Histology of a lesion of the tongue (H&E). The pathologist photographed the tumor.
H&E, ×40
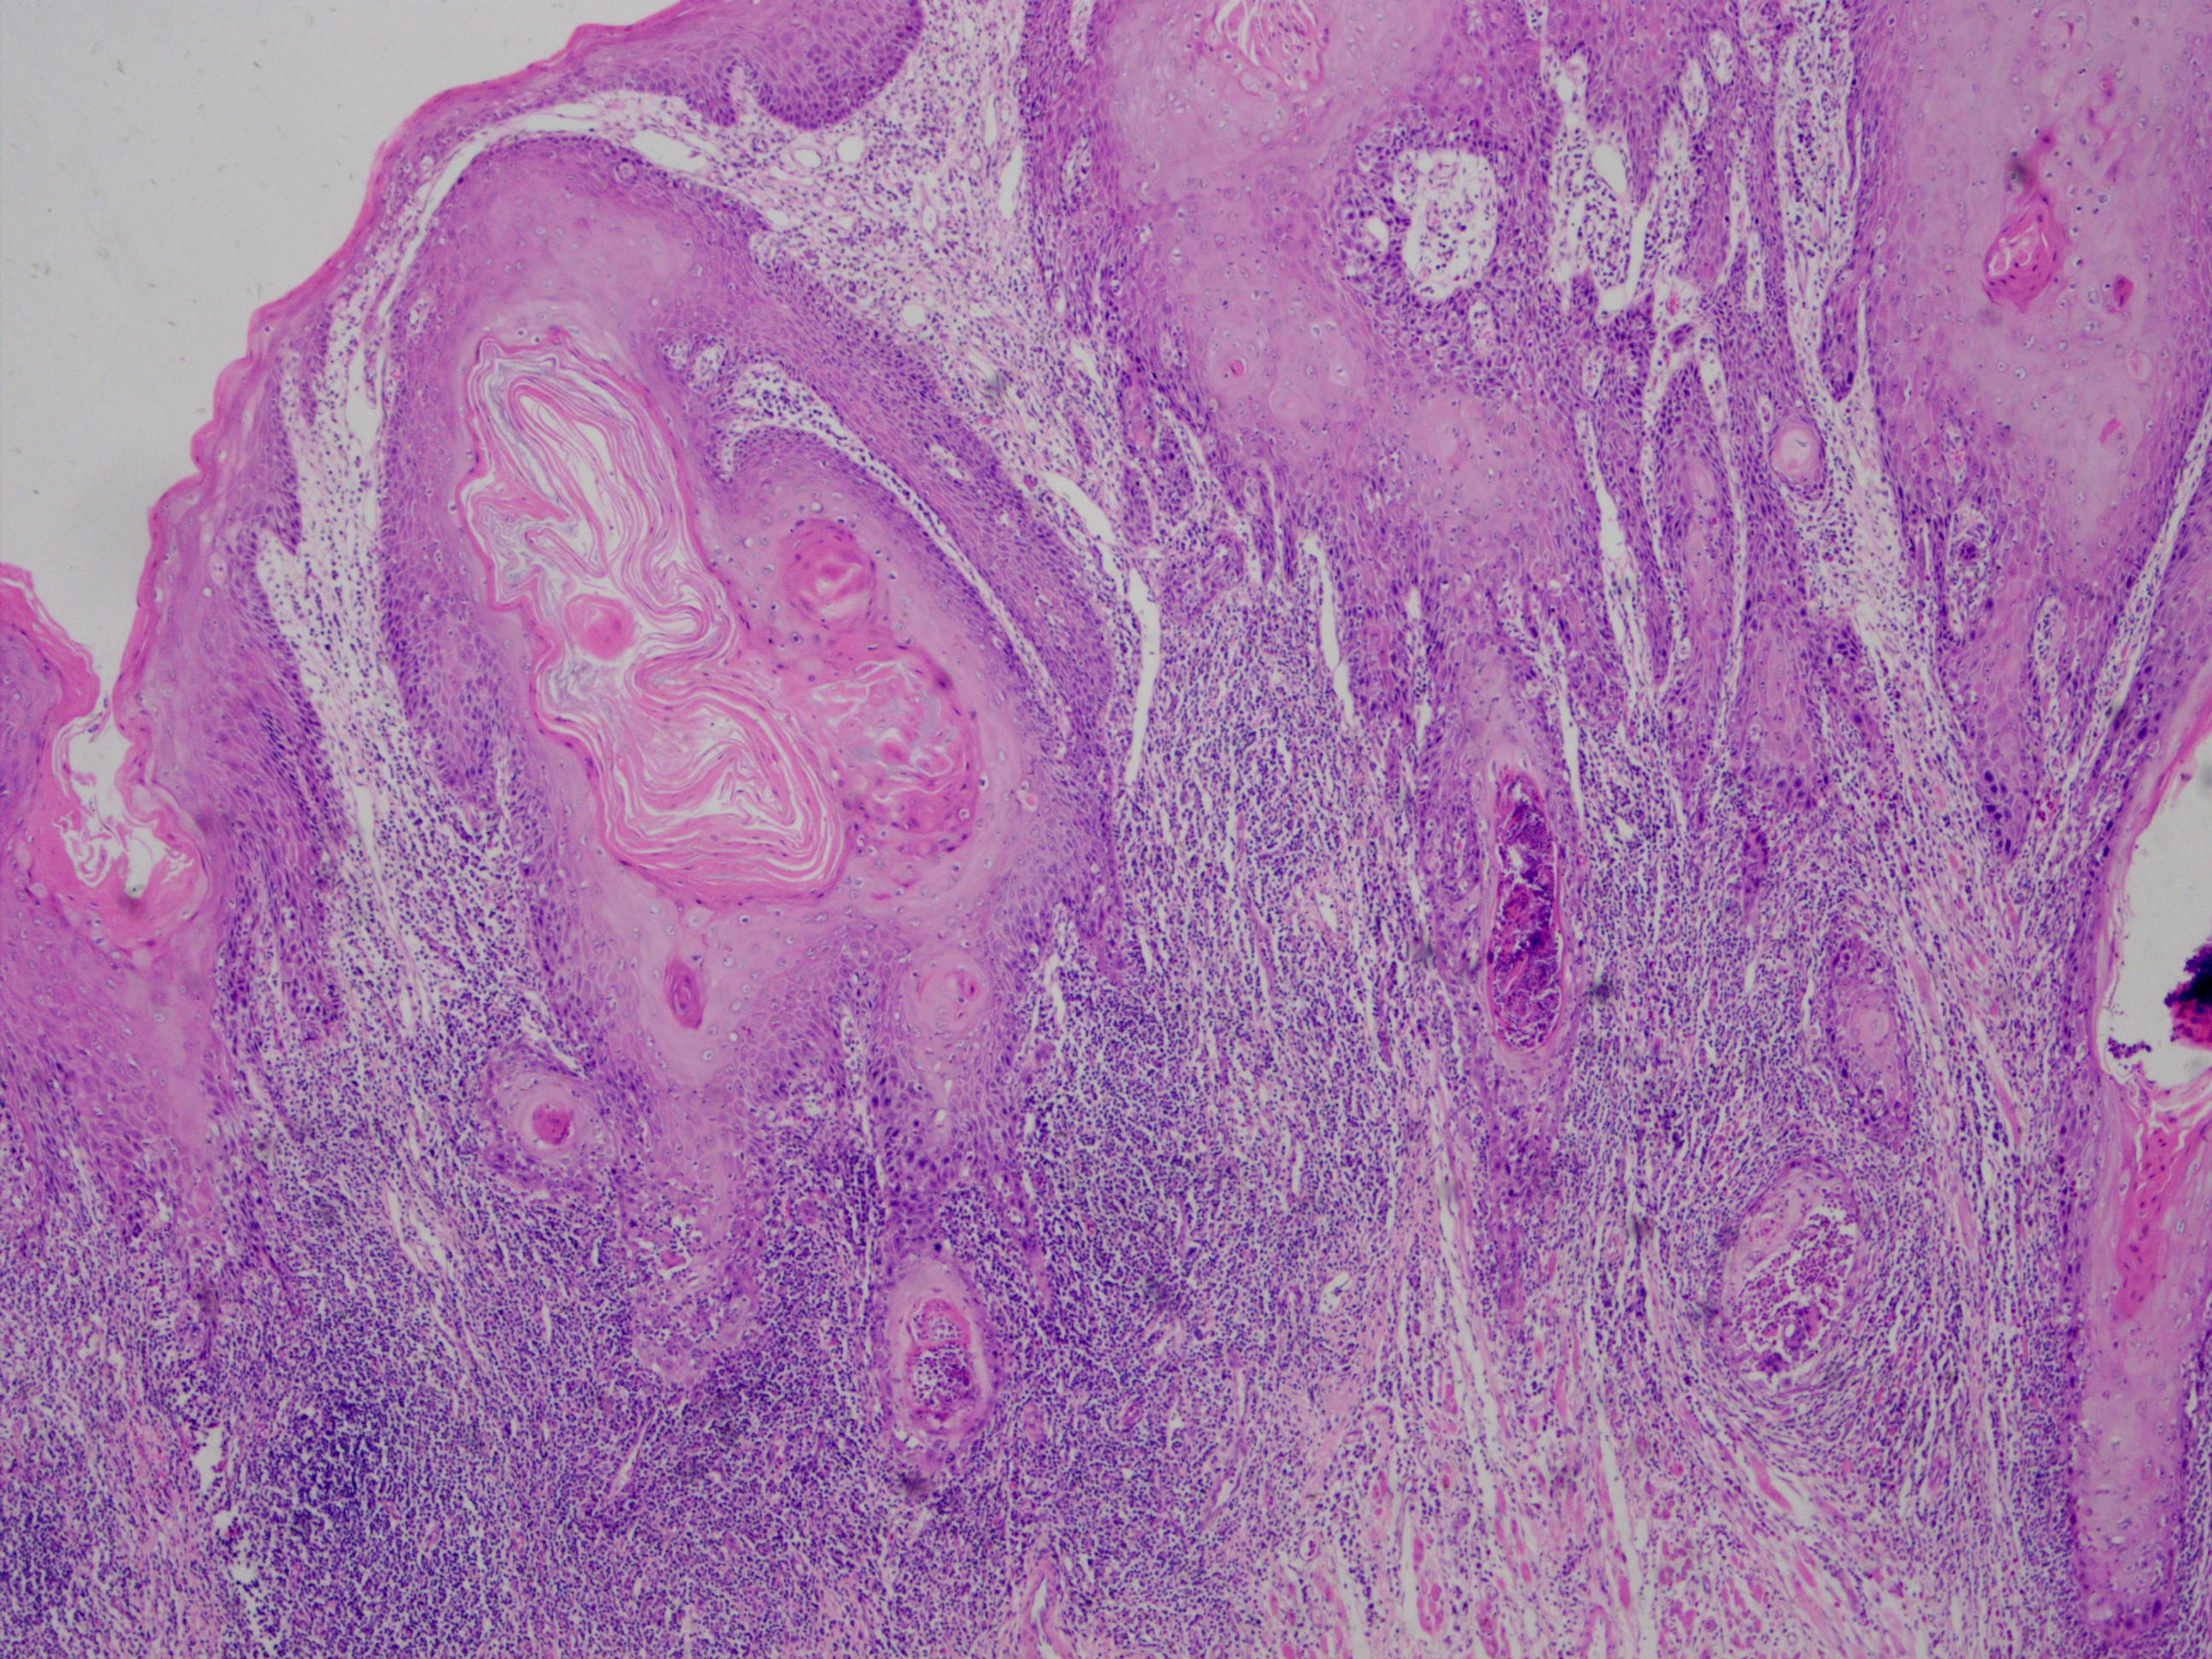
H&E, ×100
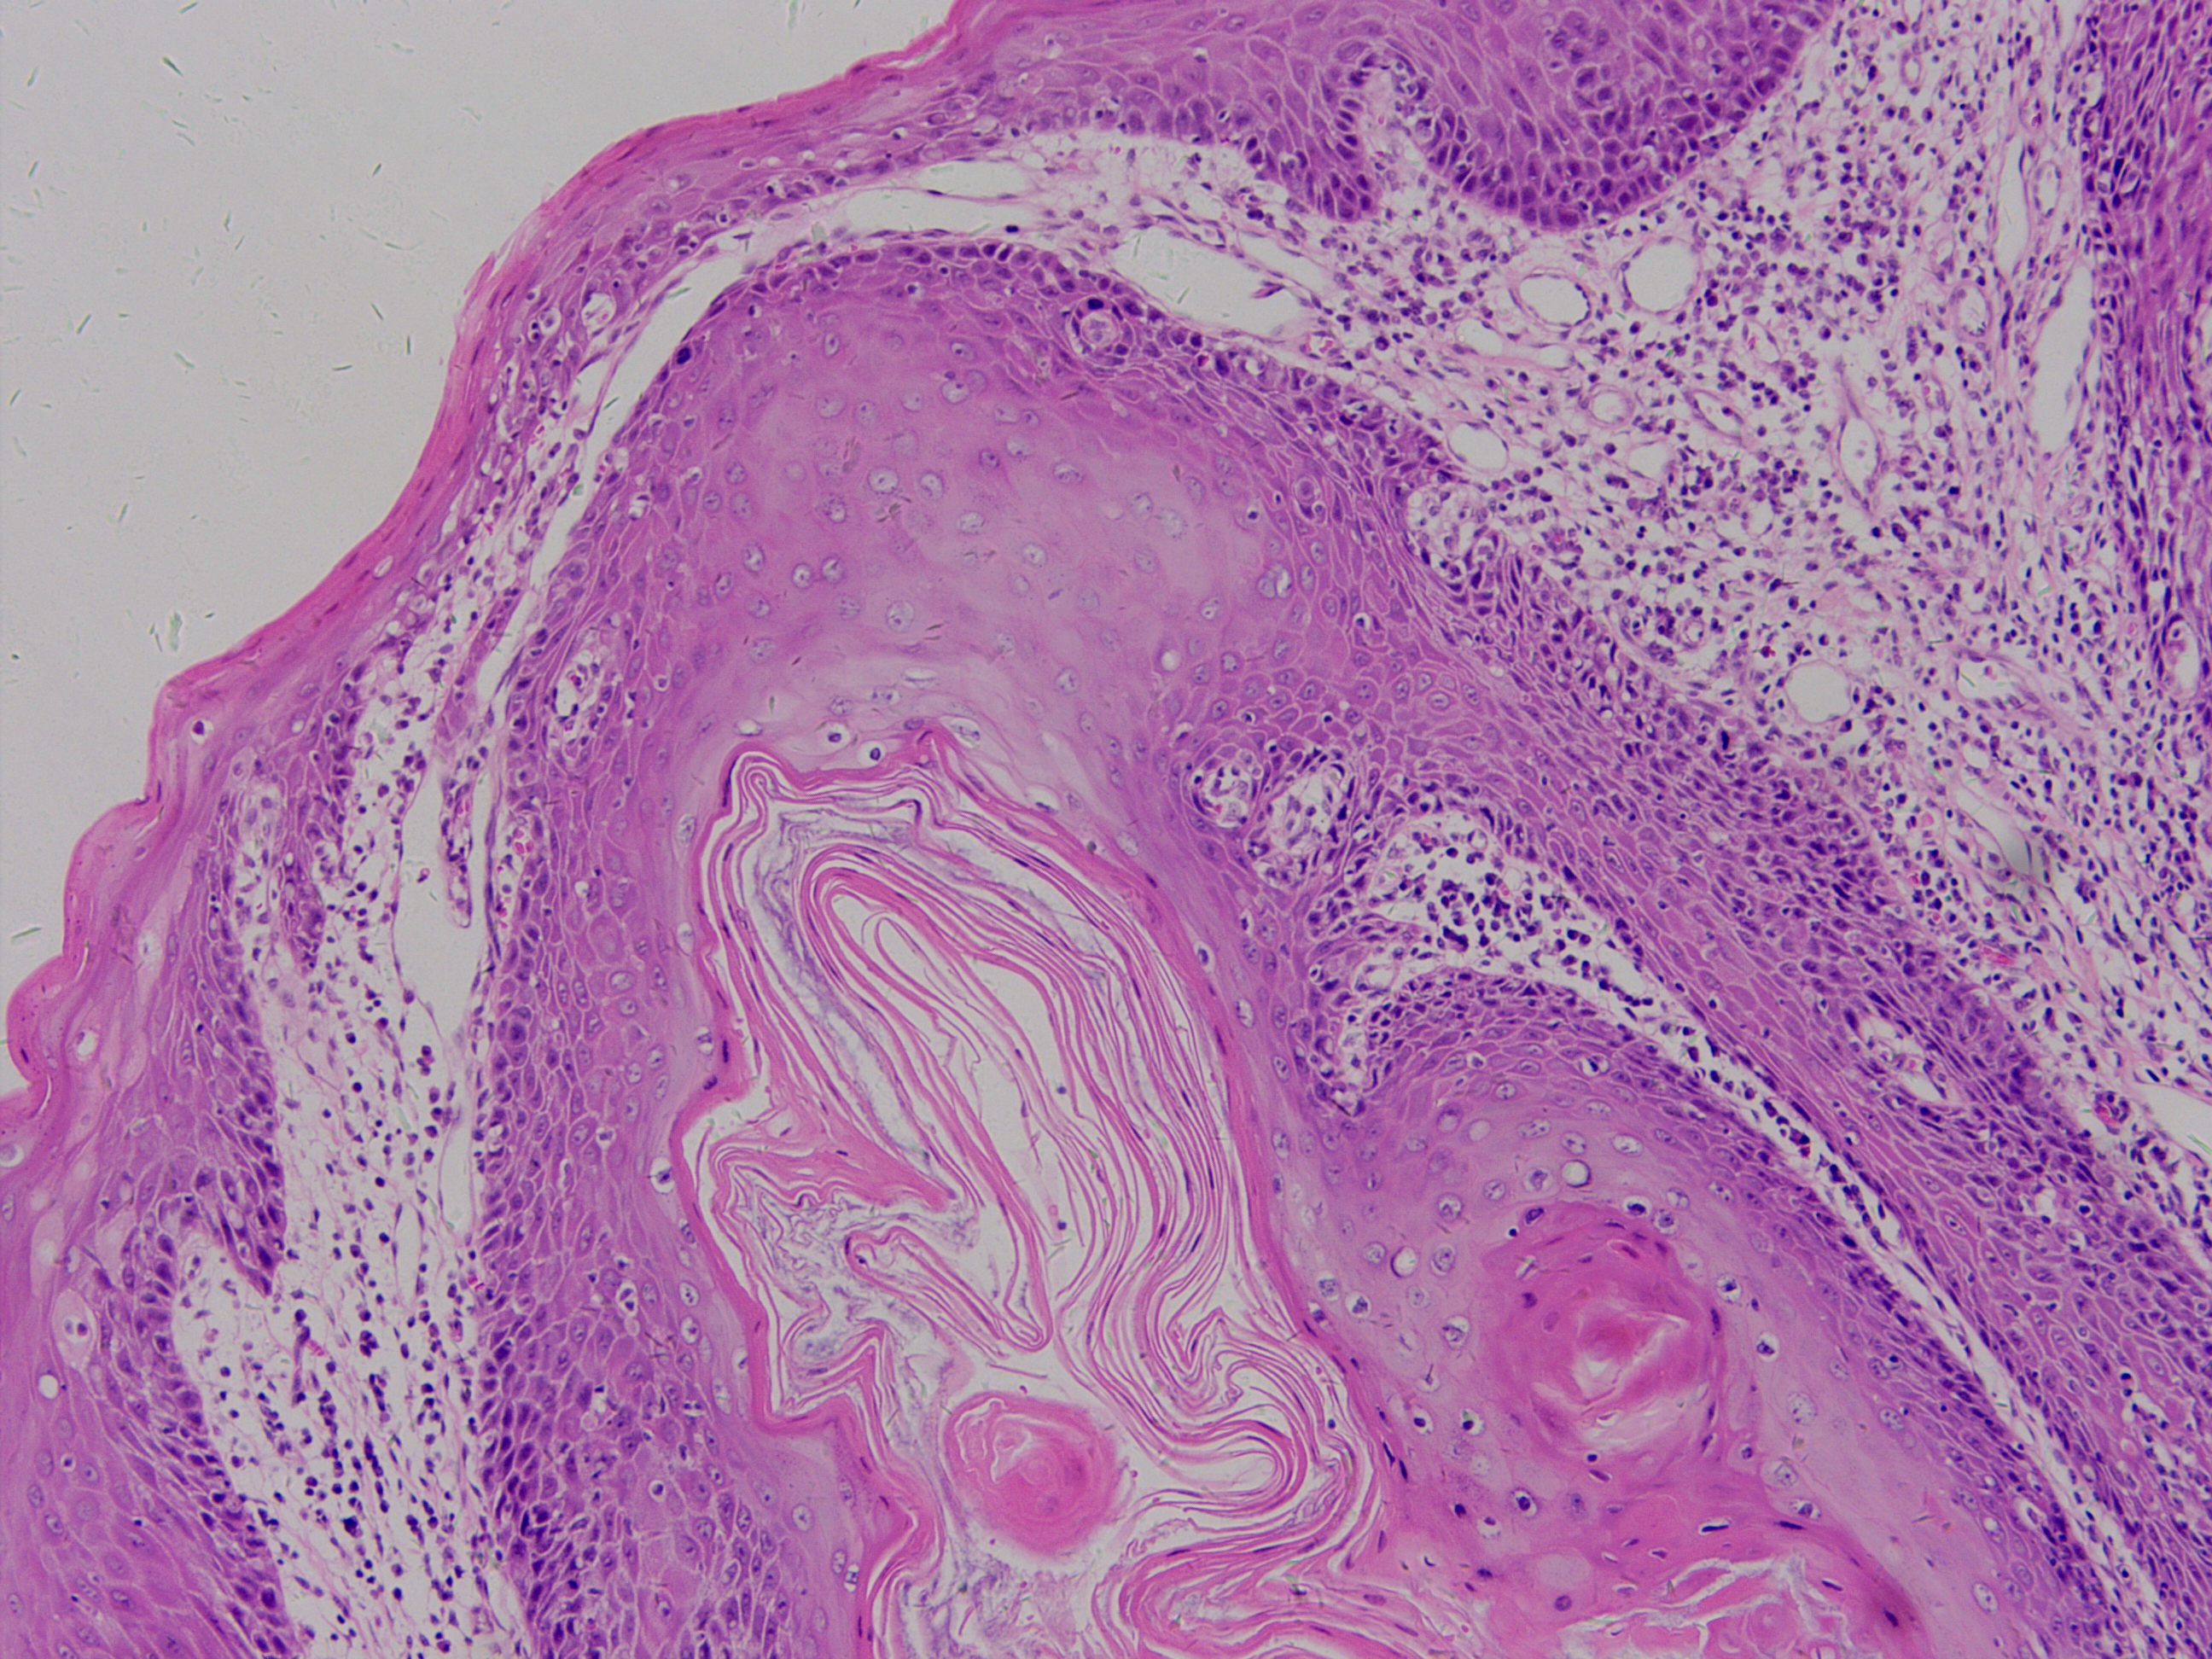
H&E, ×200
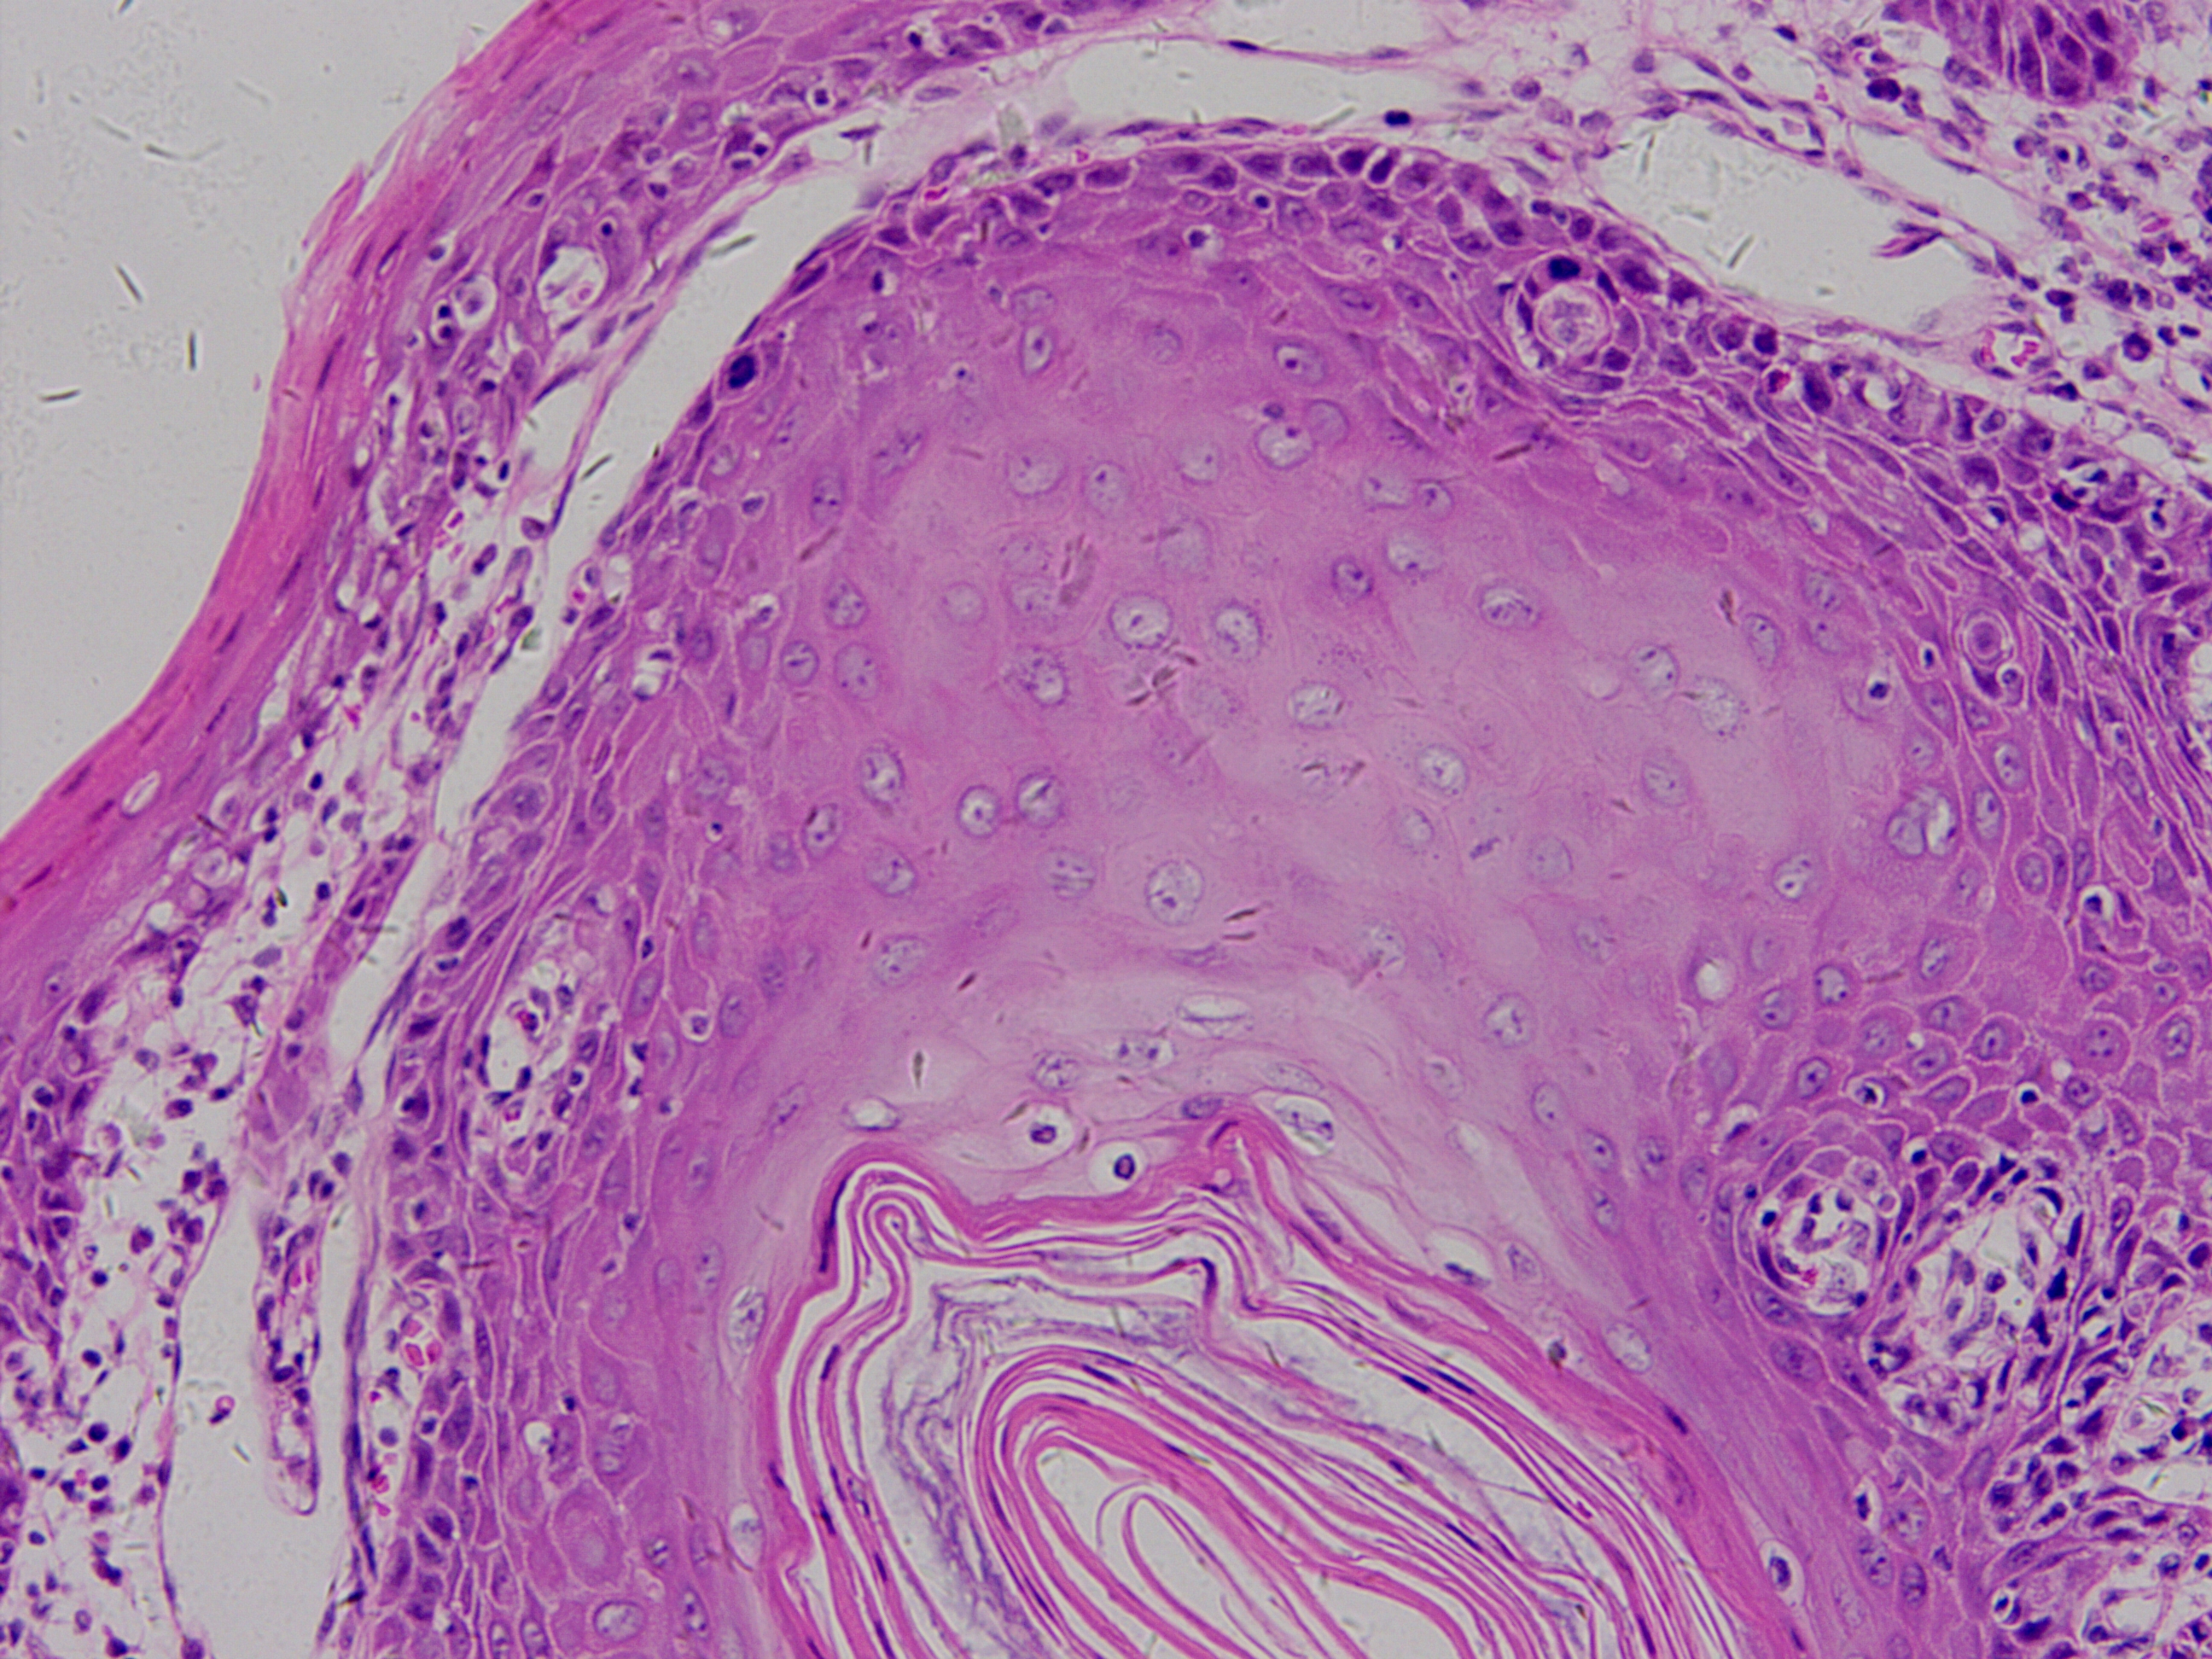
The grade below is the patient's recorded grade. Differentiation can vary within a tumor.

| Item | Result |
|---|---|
| Diagnosis | oral squamous cell carcinoma |
| Histologic grade | well differentiated |